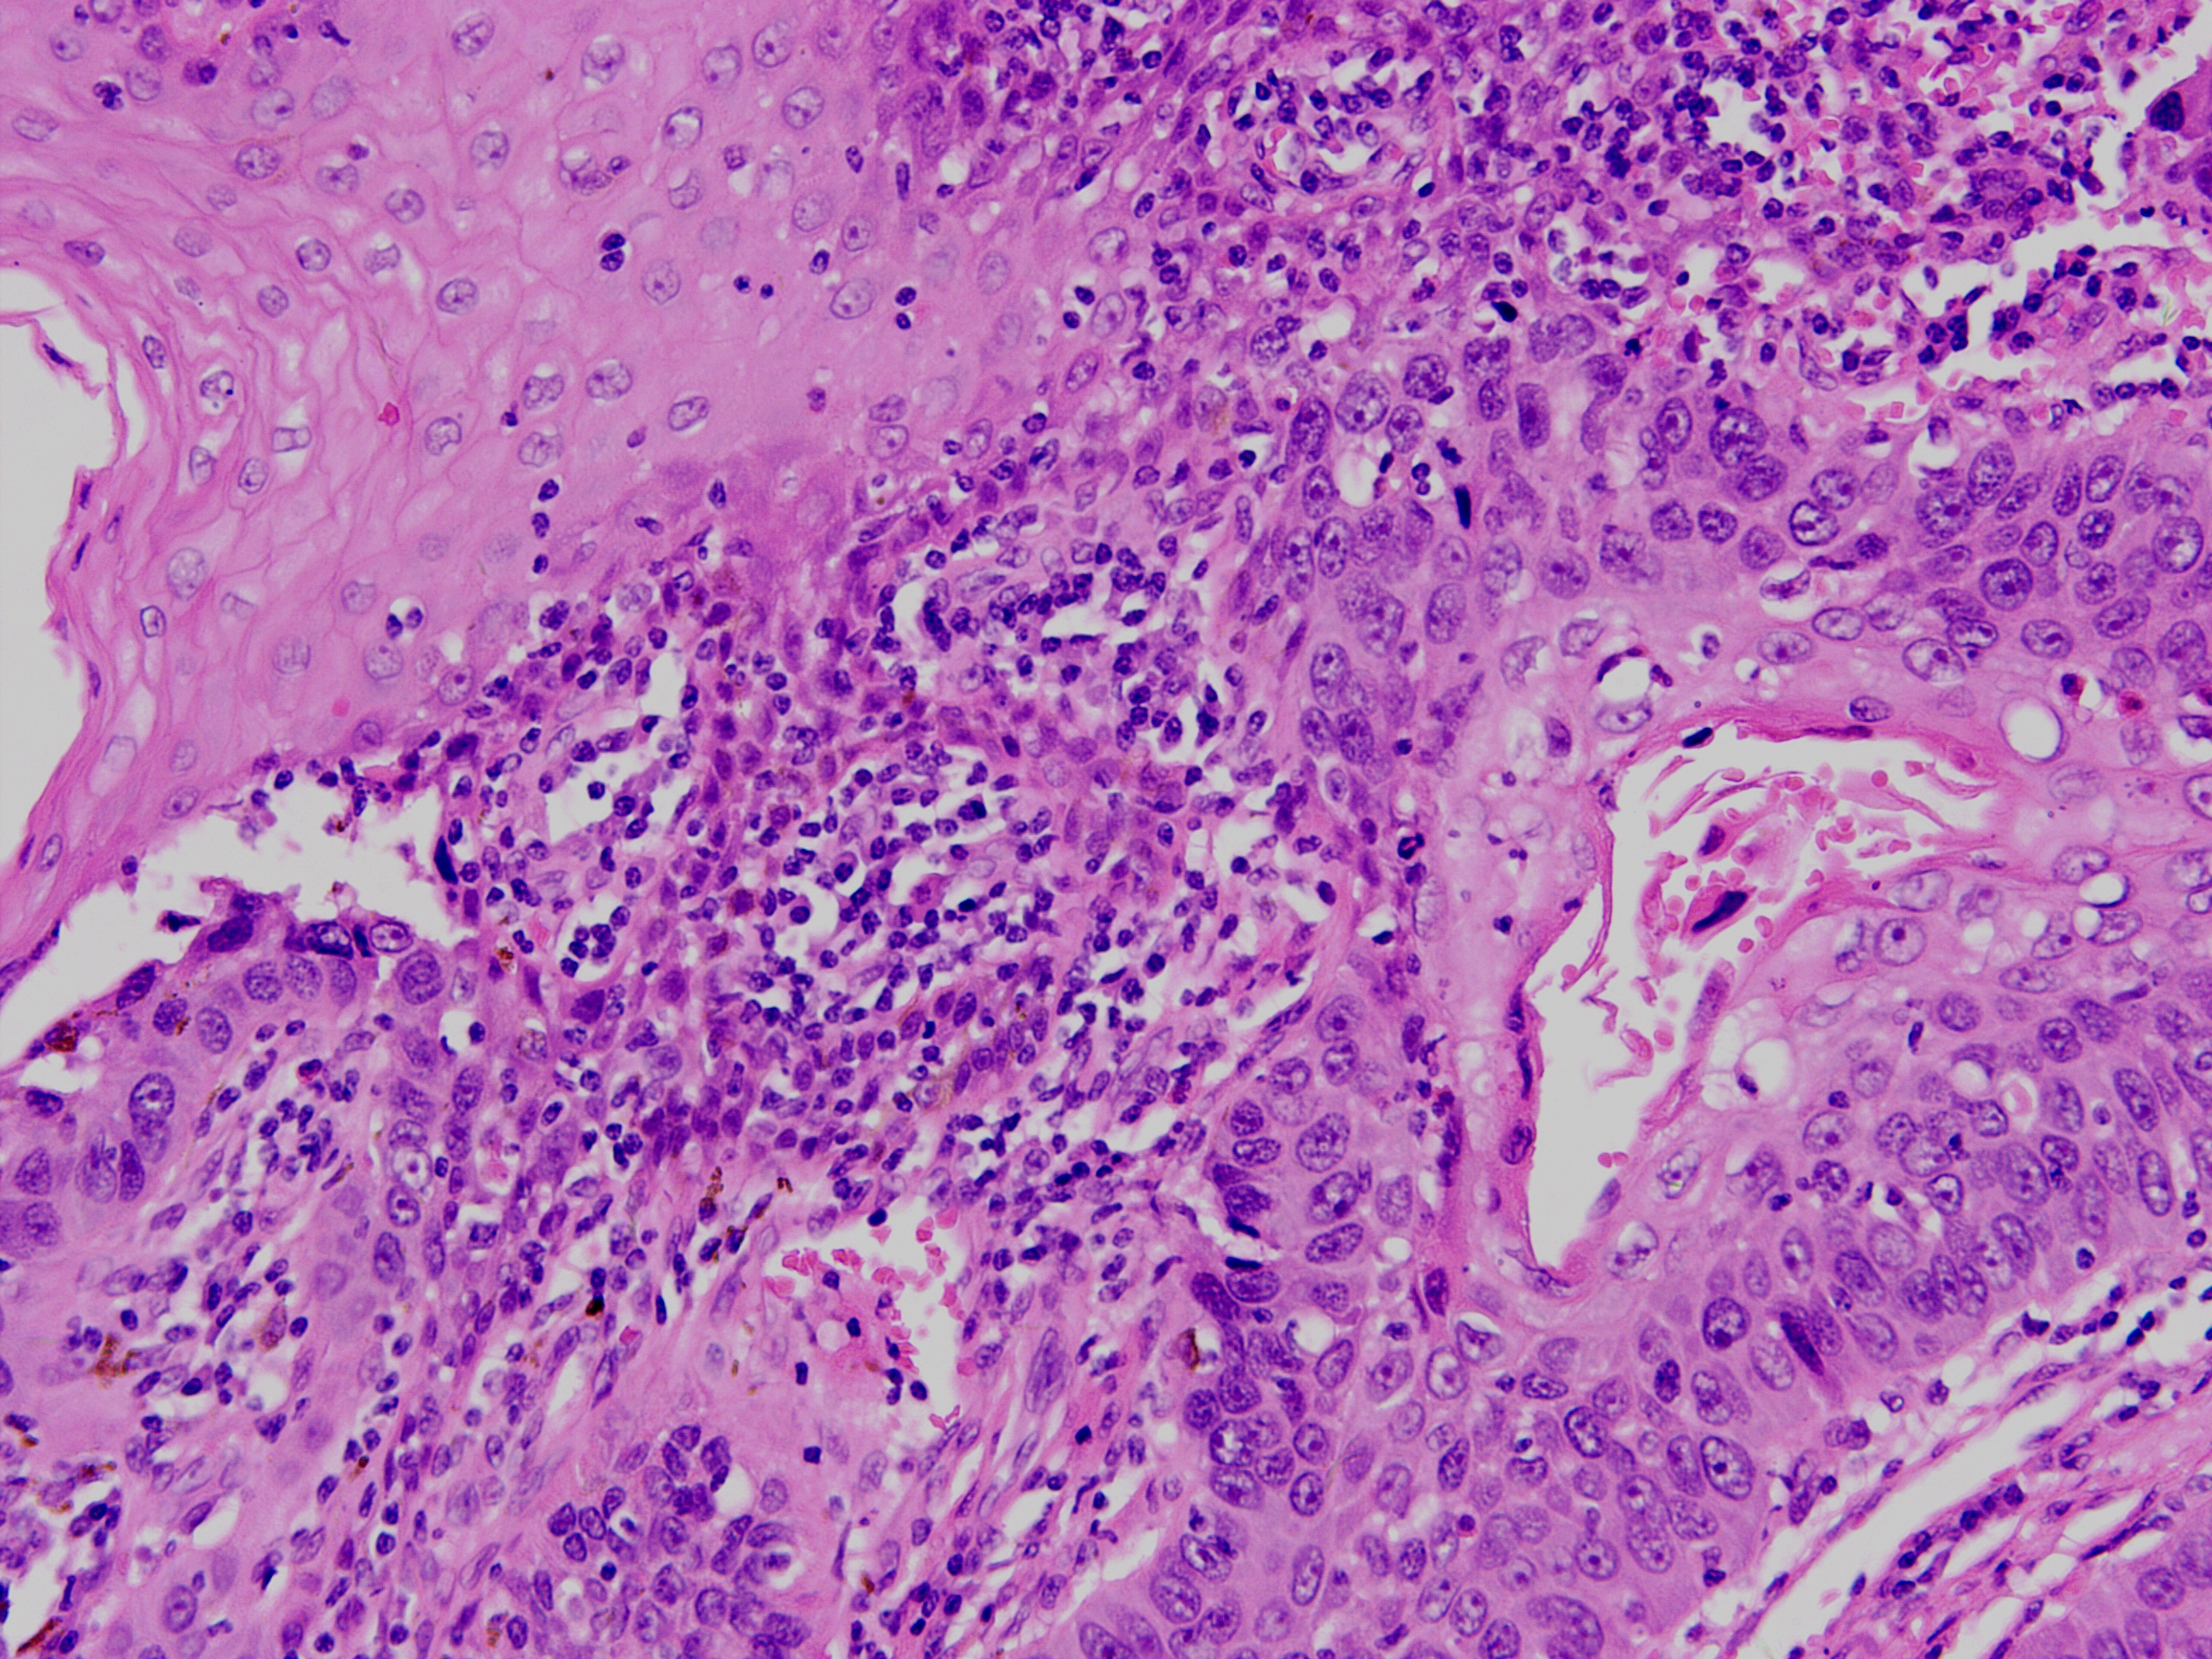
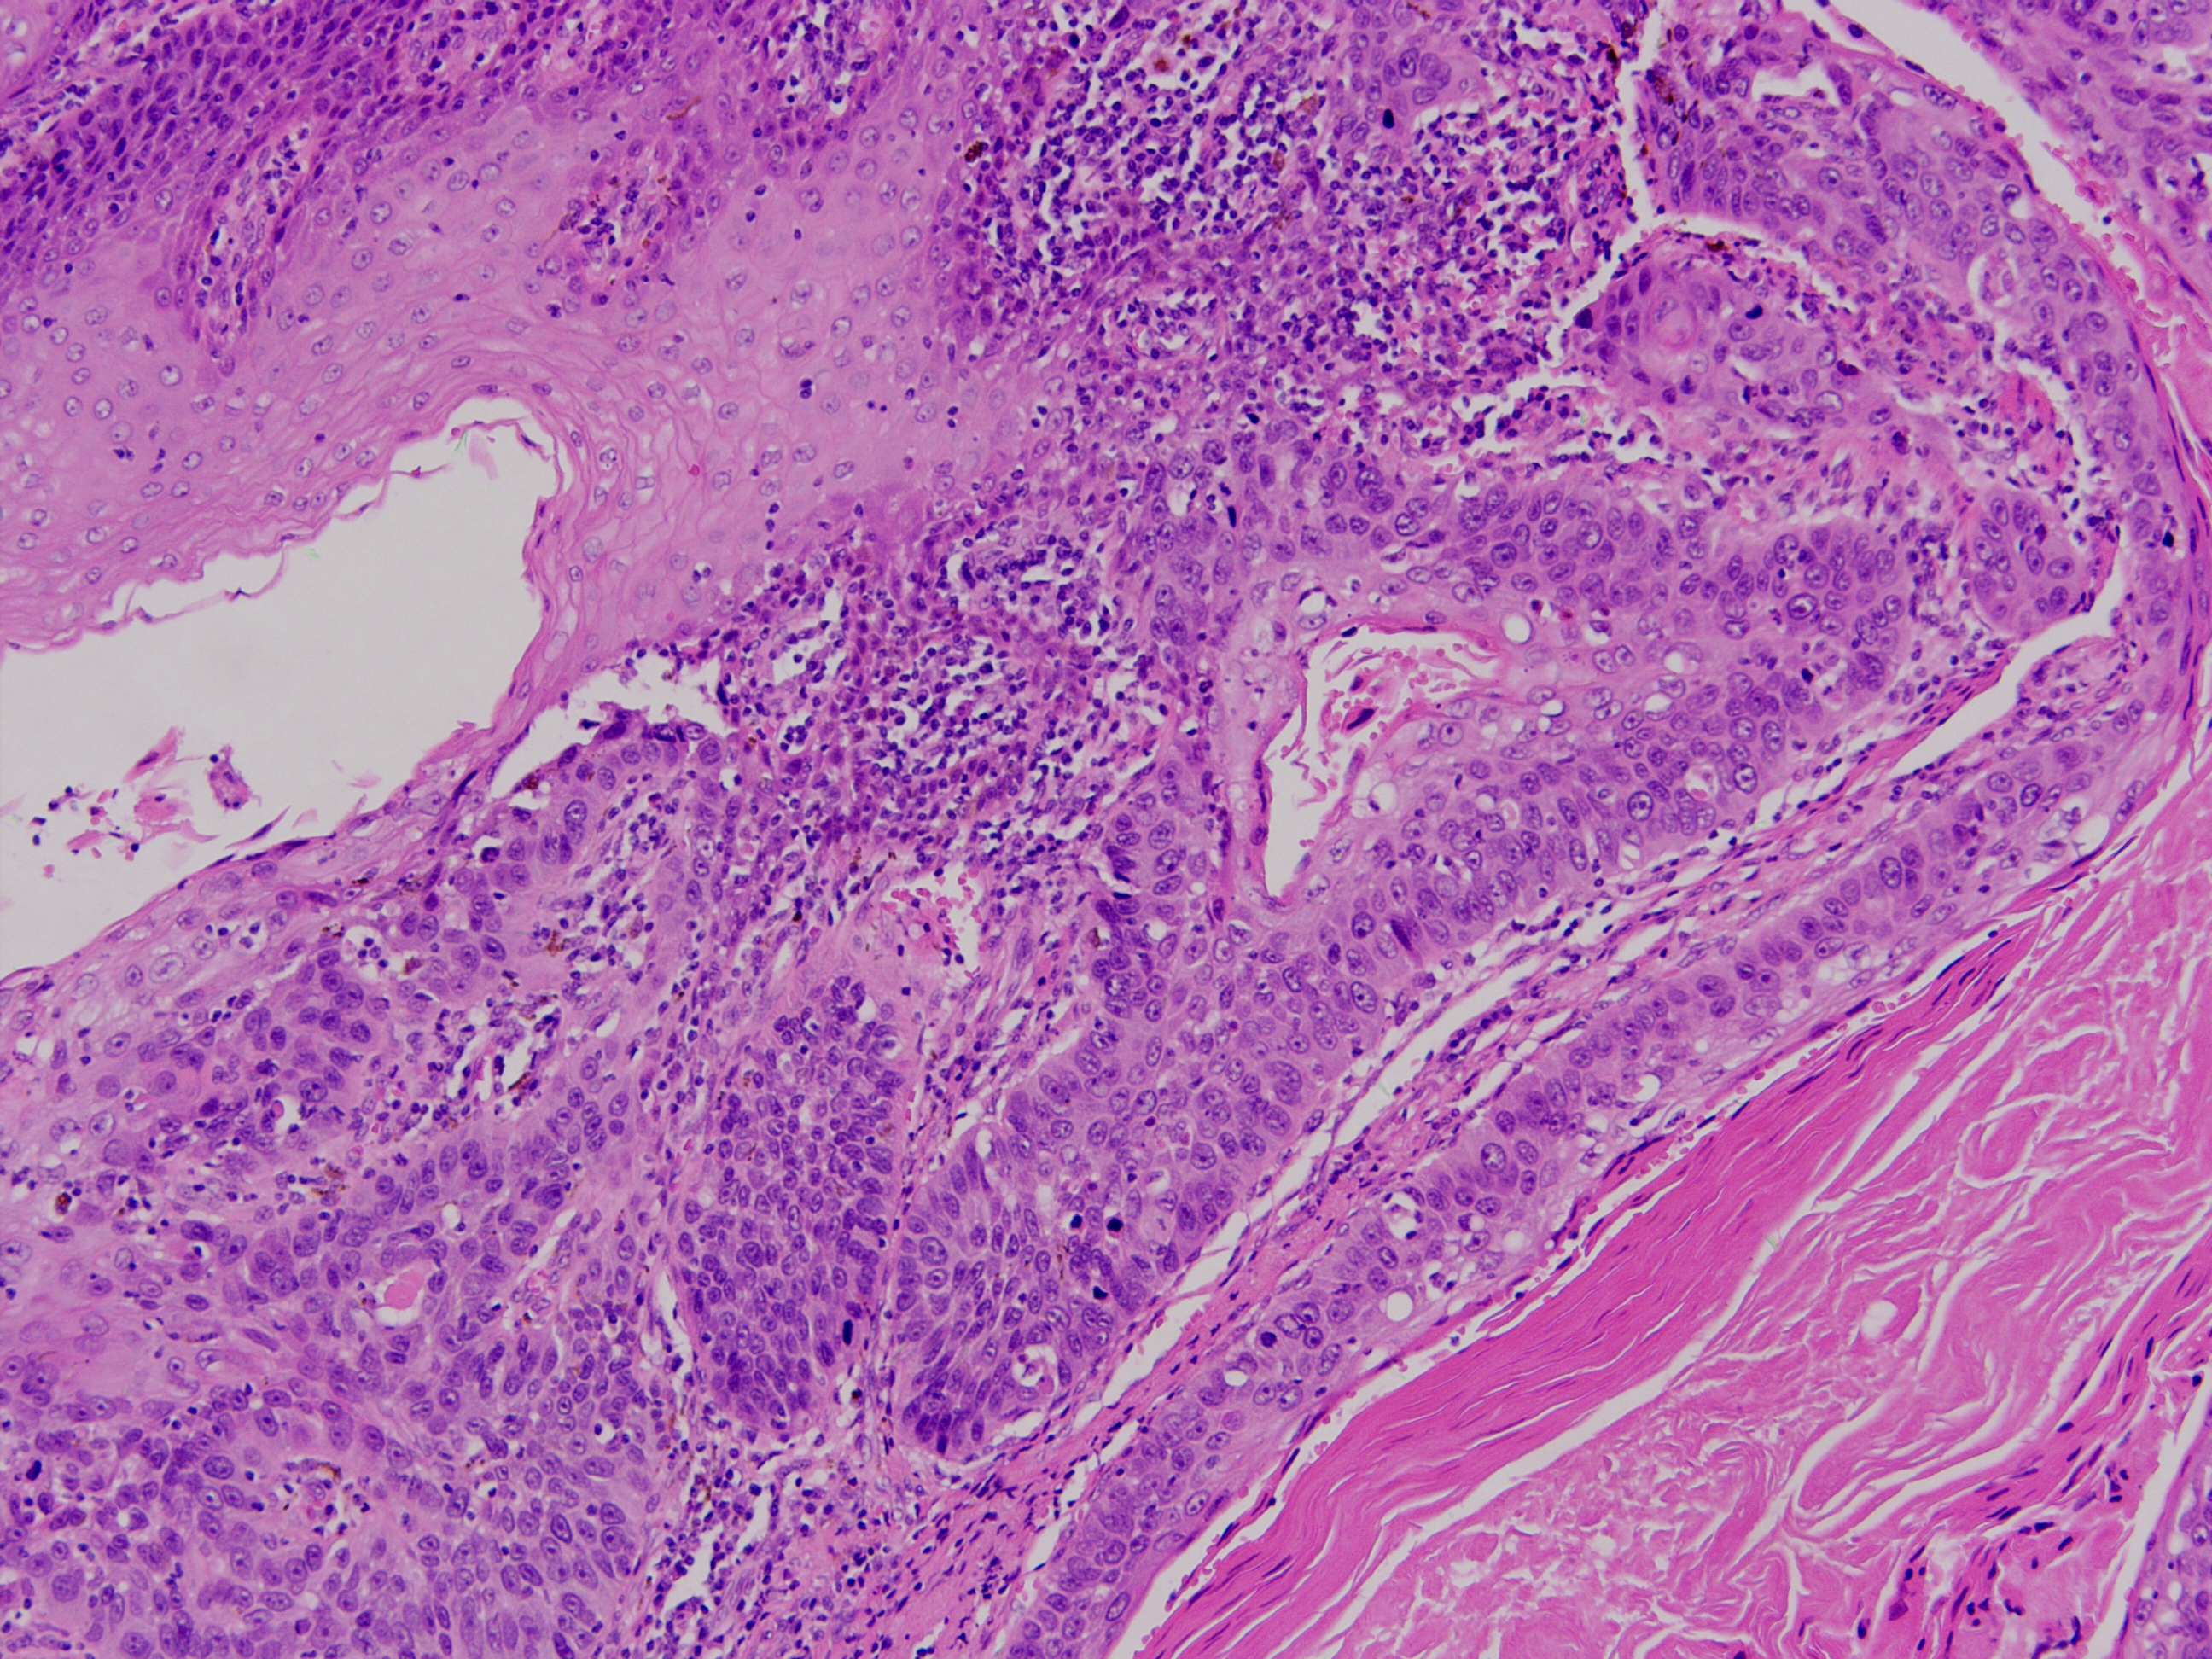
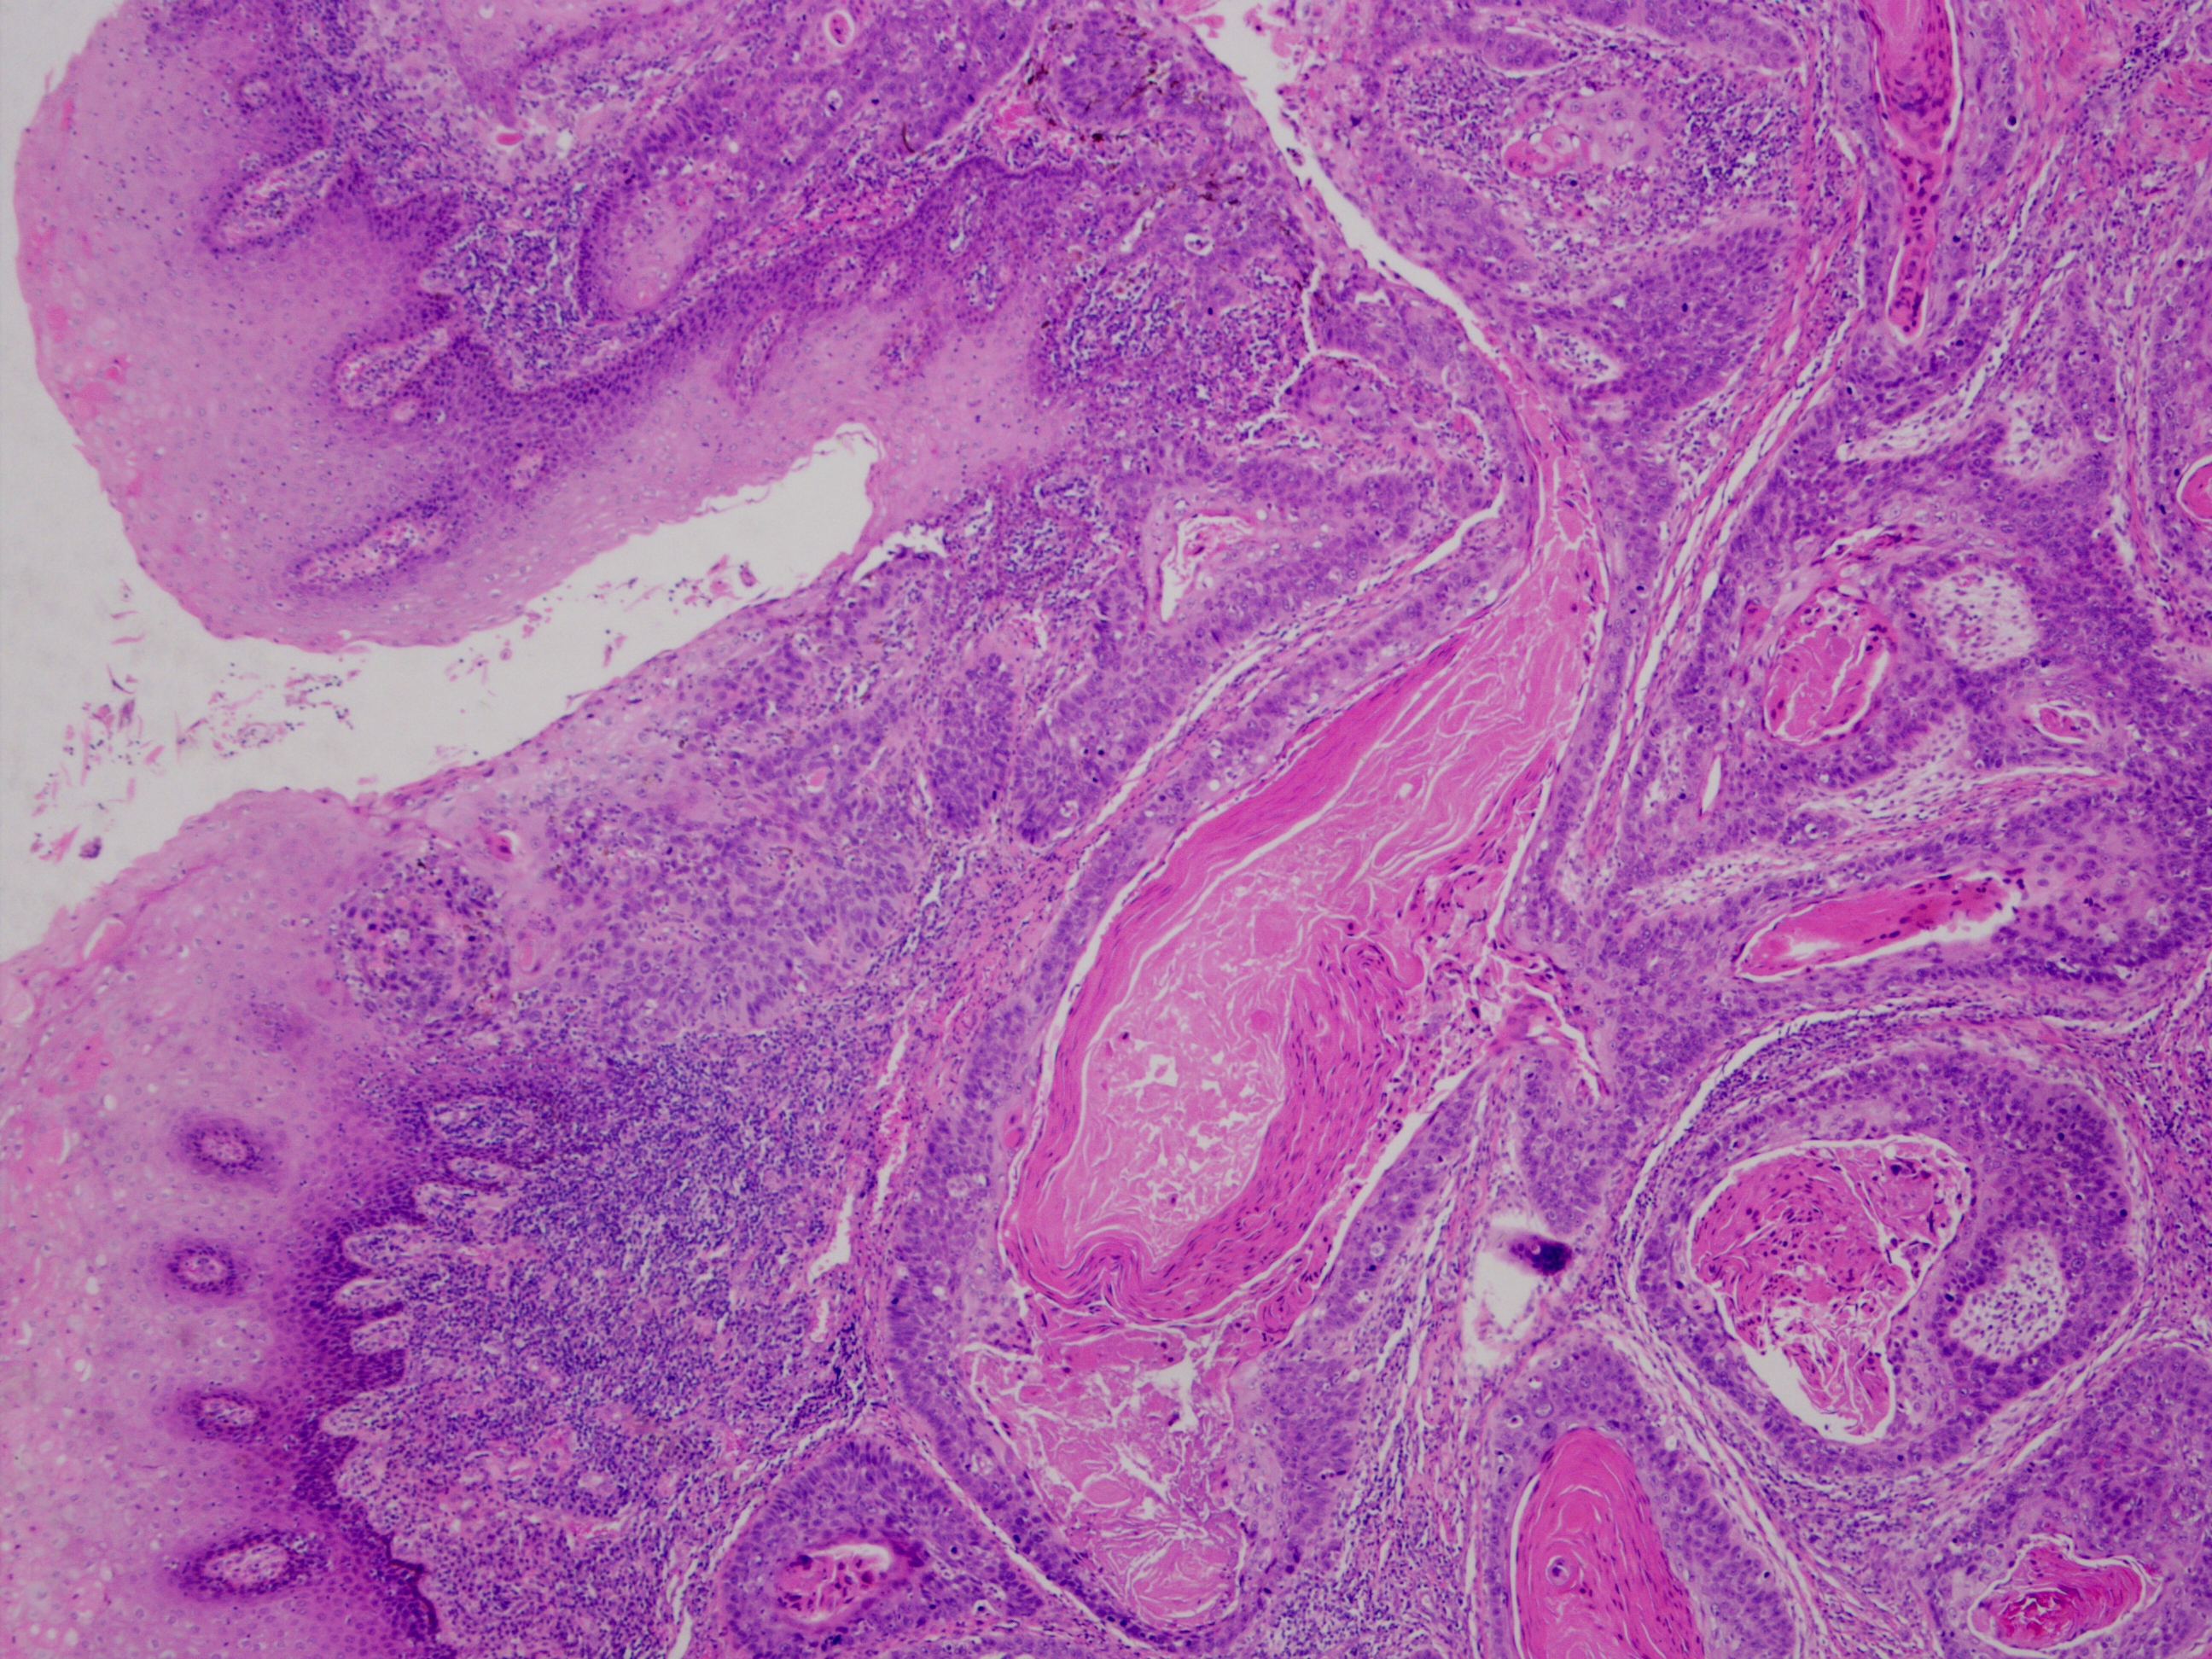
H&E-stained tissue from a patient who had surgery for a lesion of the gingiva or jaw. The photos show the tumor at ×200, ×100 and ×40, in that order.
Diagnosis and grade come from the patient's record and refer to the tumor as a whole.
{
  "diagnosis": "squamous cell carcinoma",
  "differentiation": "well differentiated"
}